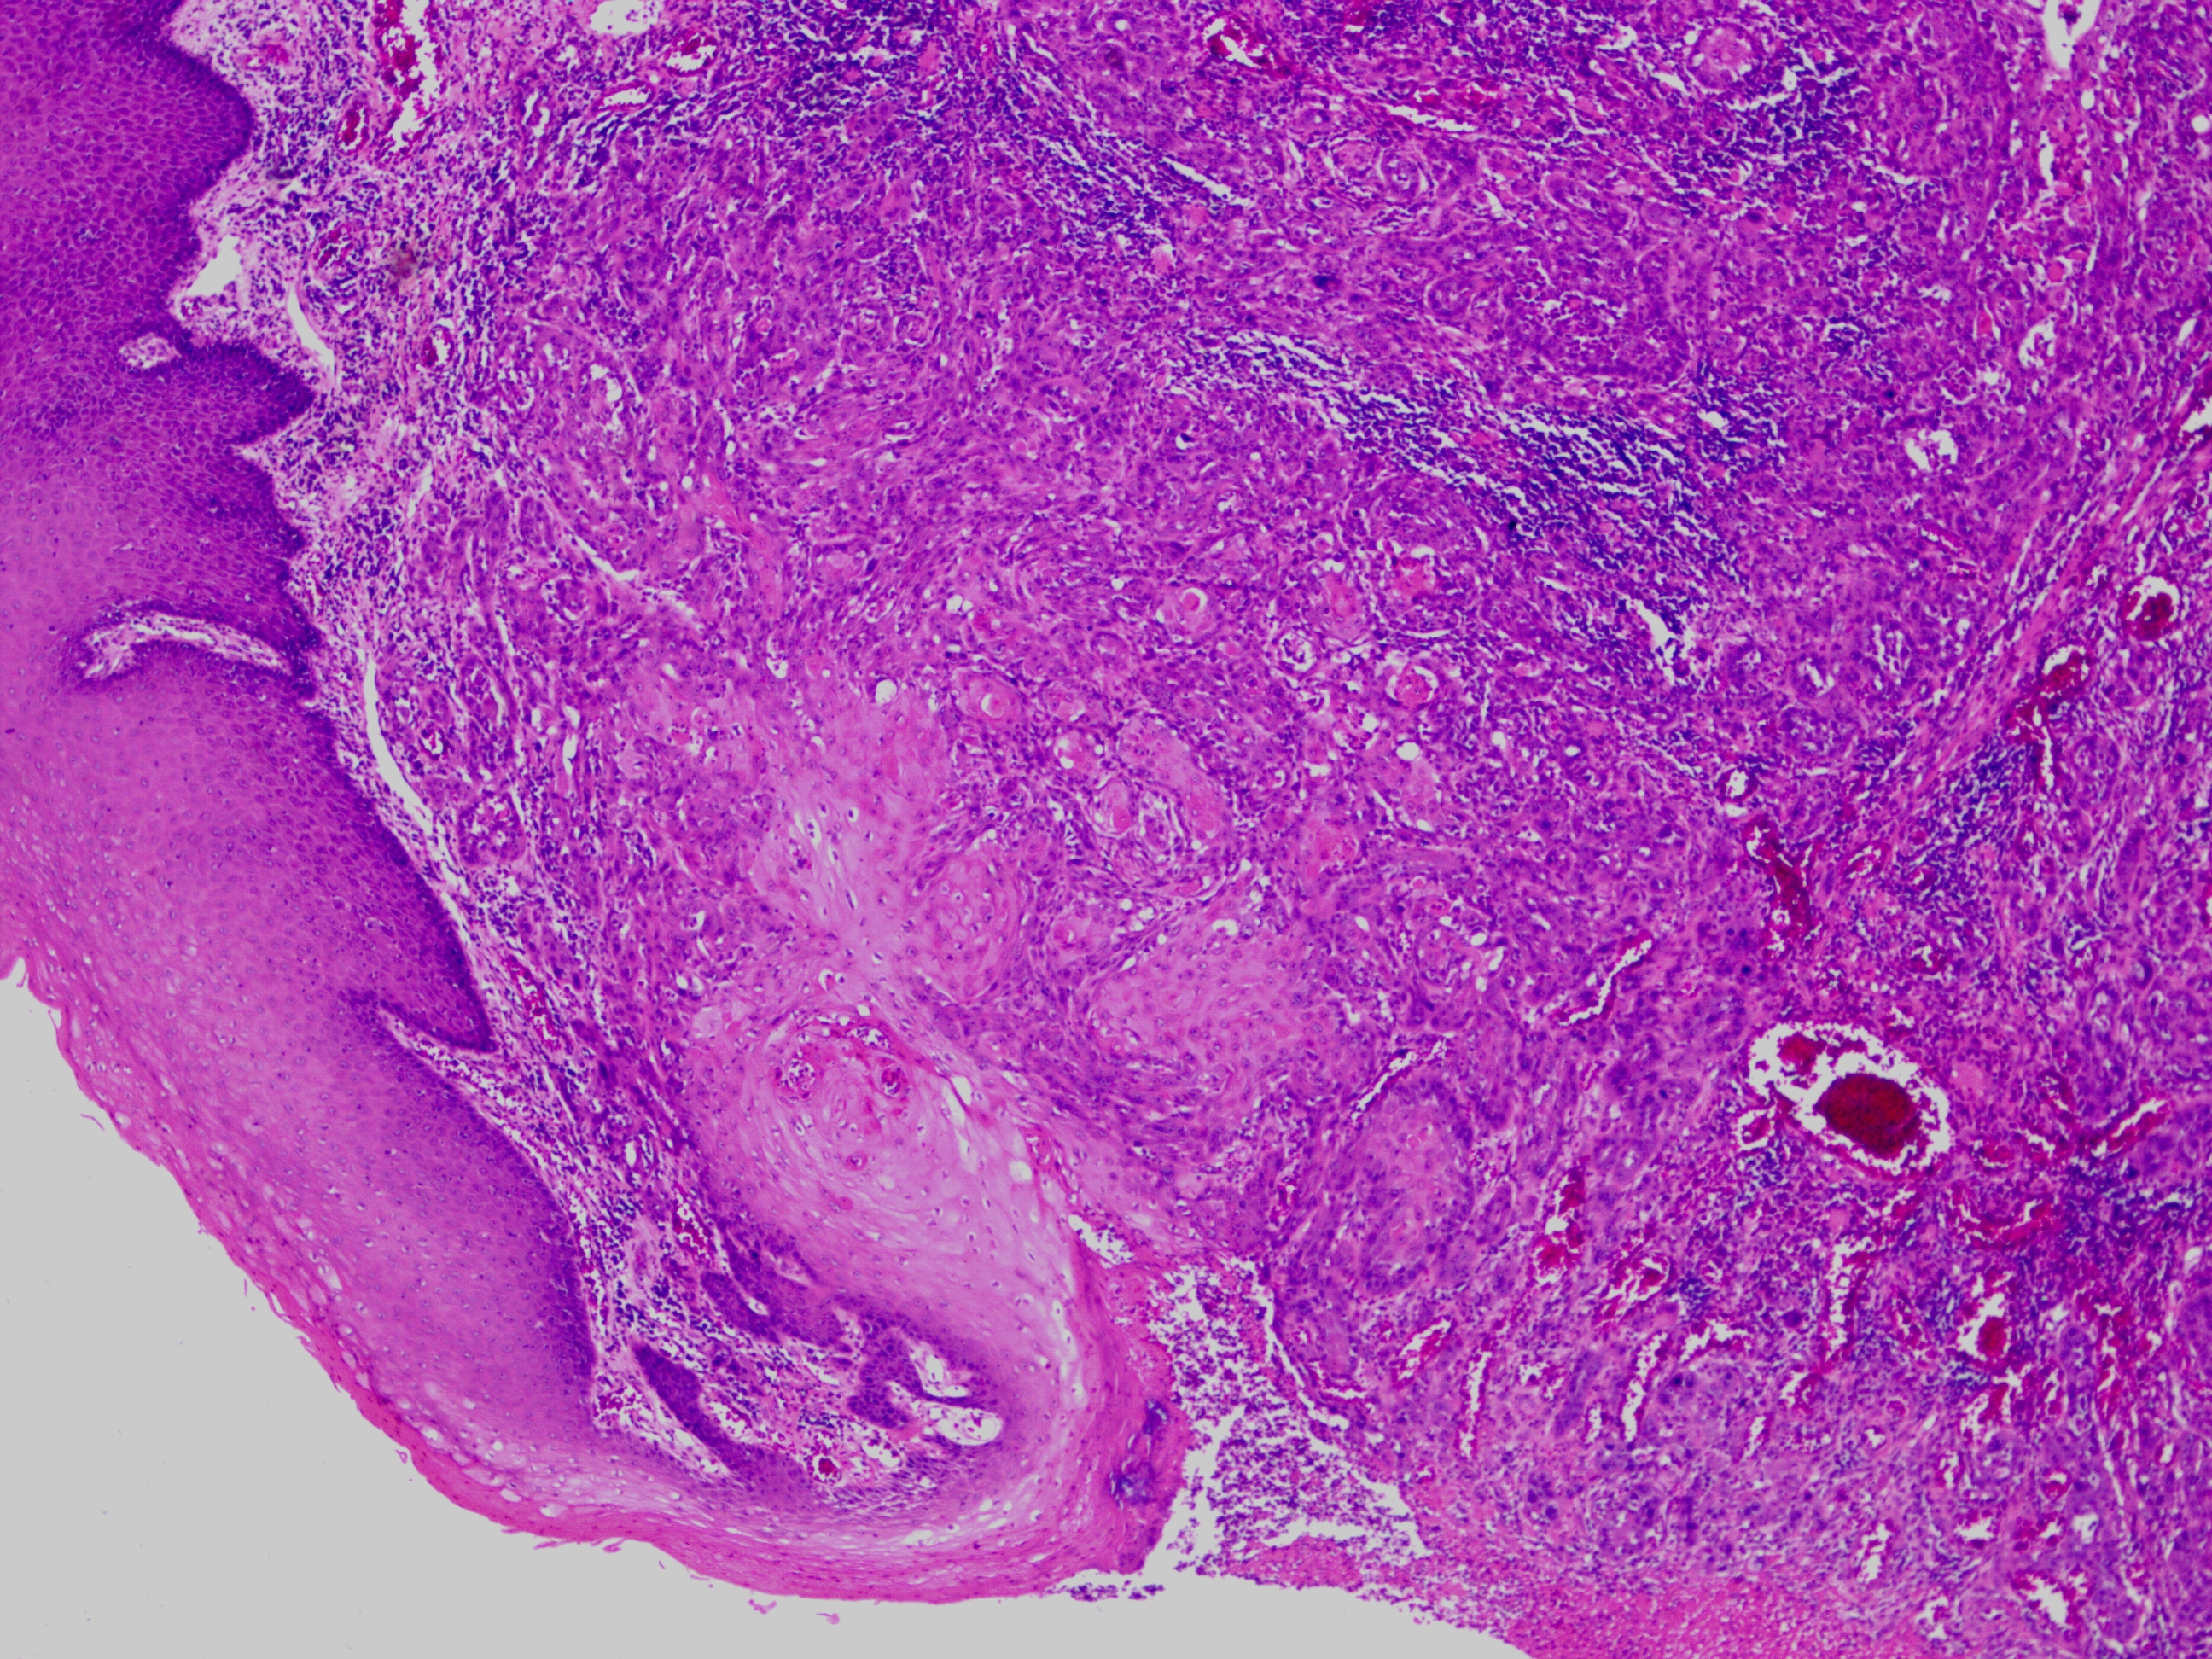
Image 1: H&E stain, total magnification 40×.
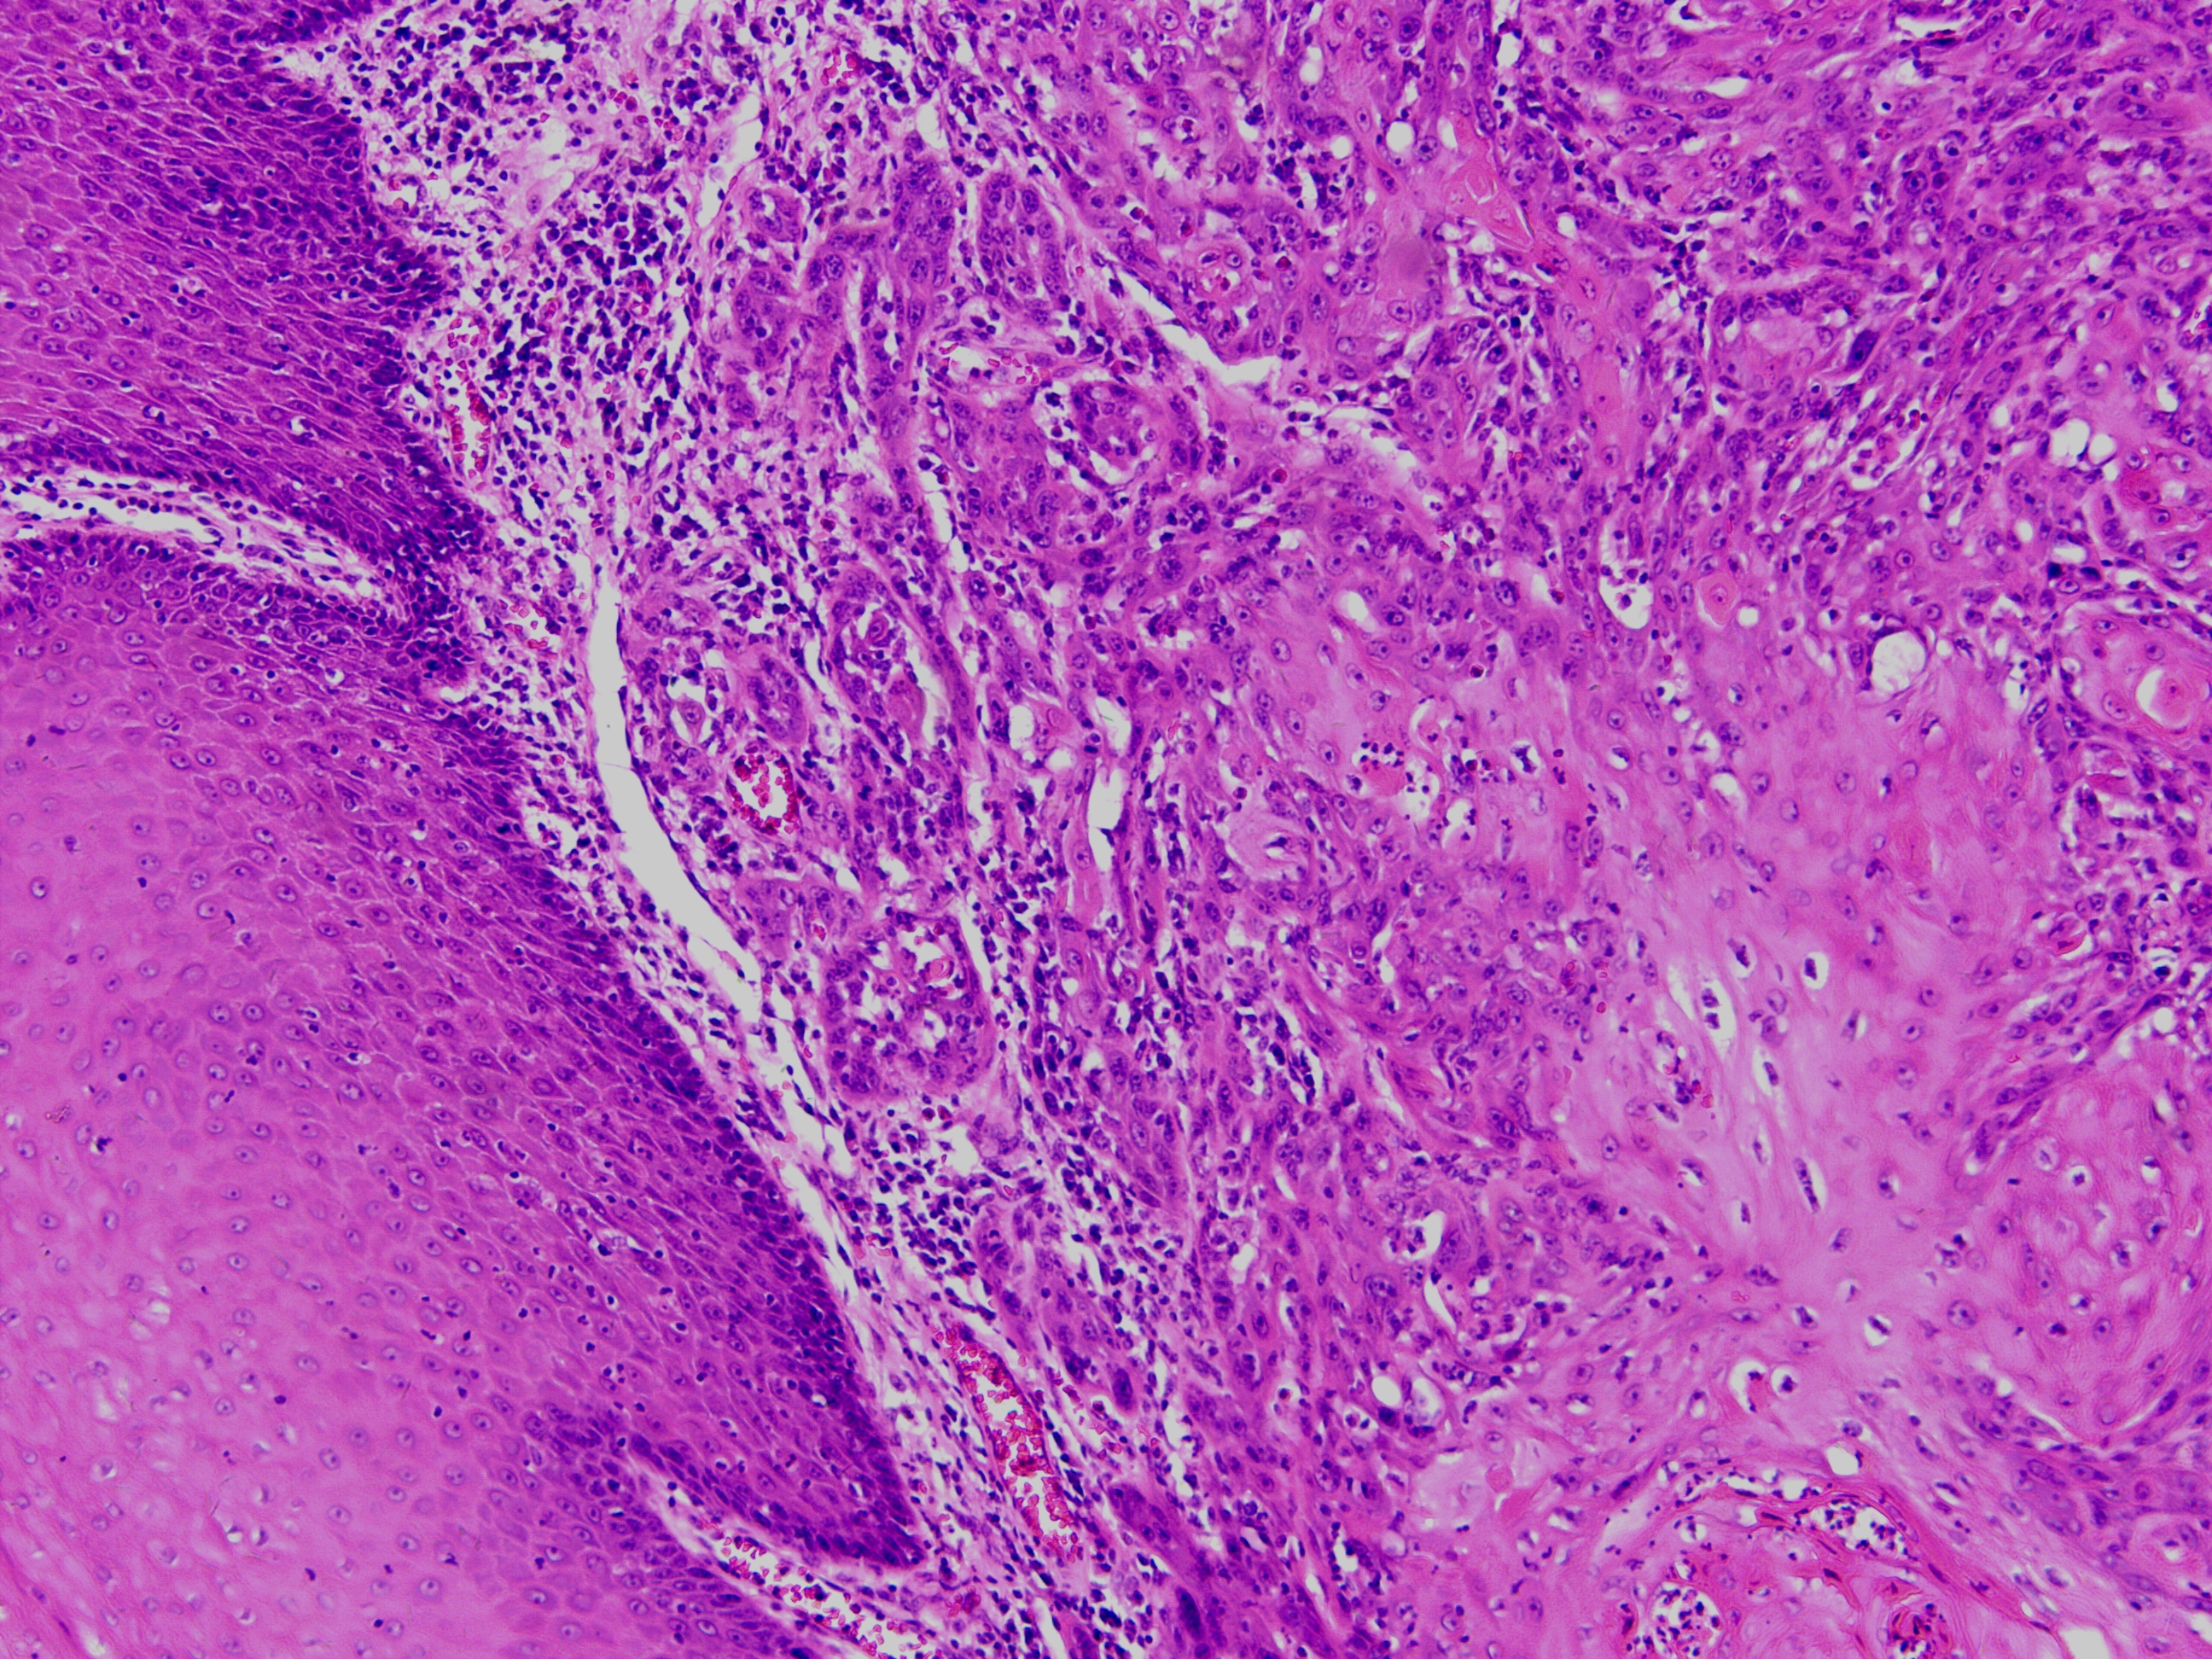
Image 2: H&E stain, total magnification 100×.
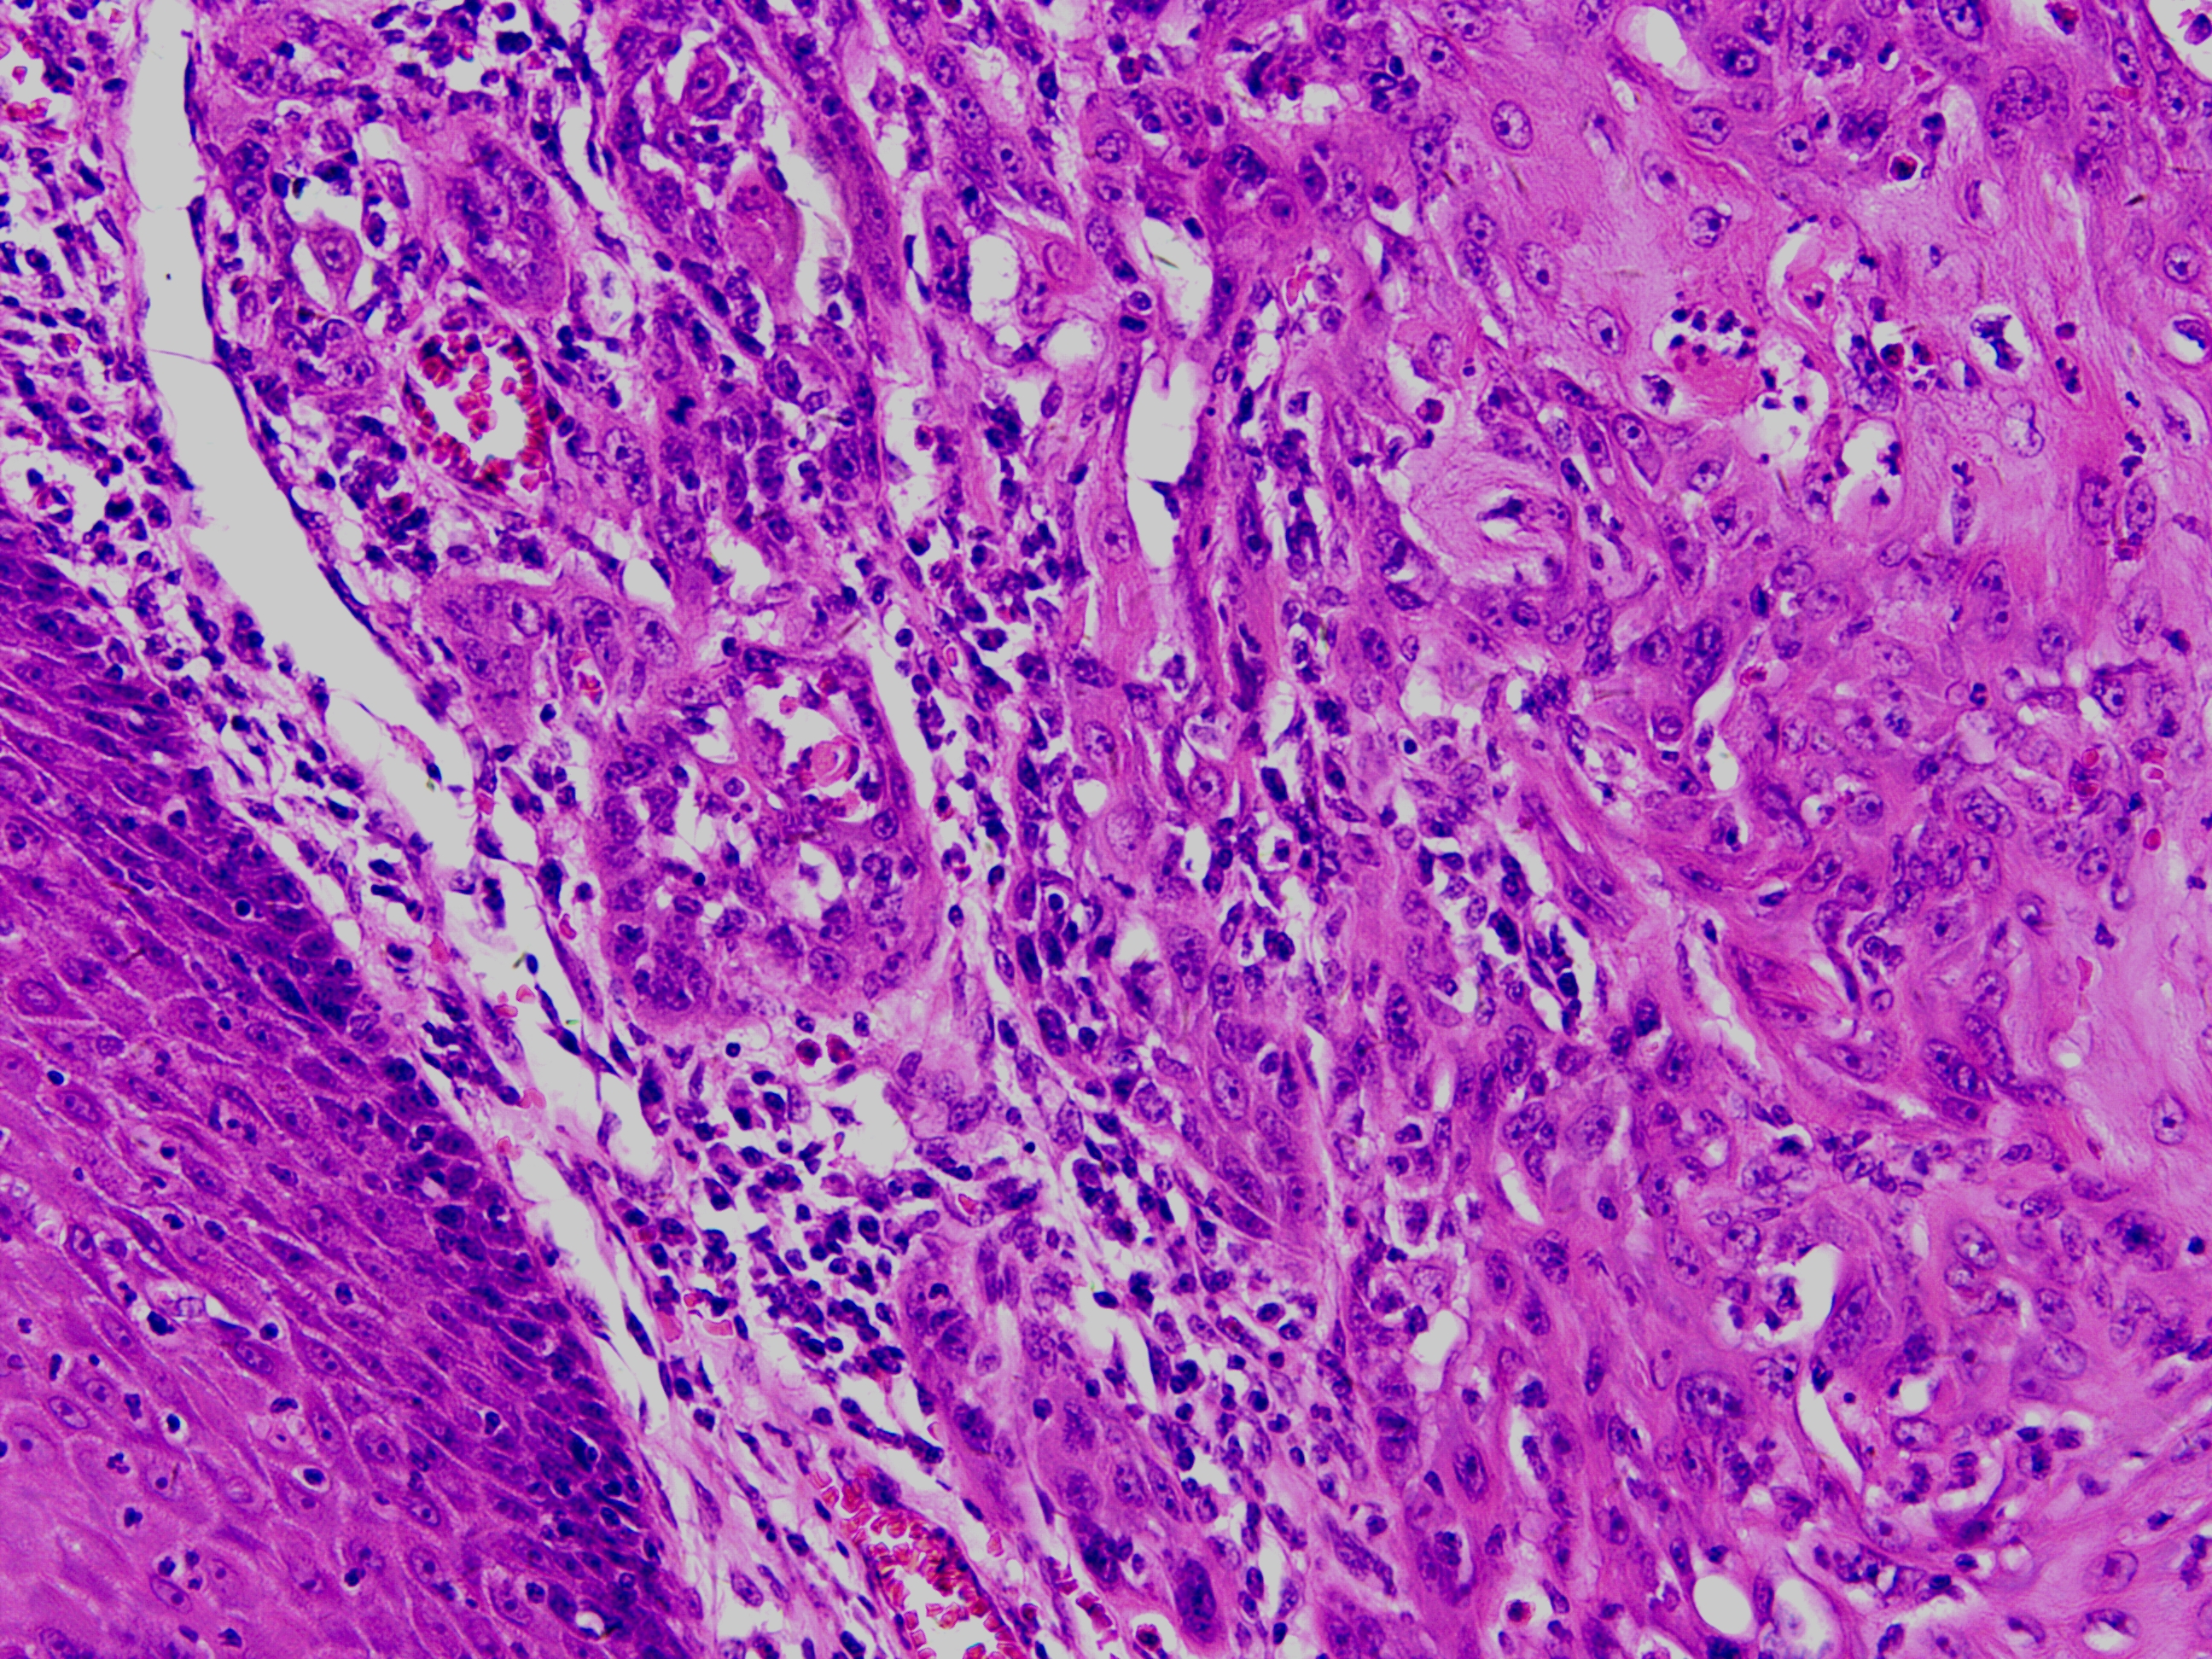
Image 3: H&E stain, total magnification 200×.
Three microscope photos: a lesion removed from the tongue, stained with H&E, showing the lesion.
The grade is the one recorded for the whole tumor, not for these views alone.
{"diagnosis": "oral squamous cell carcinoma", "differentiation": "well differentiated"}